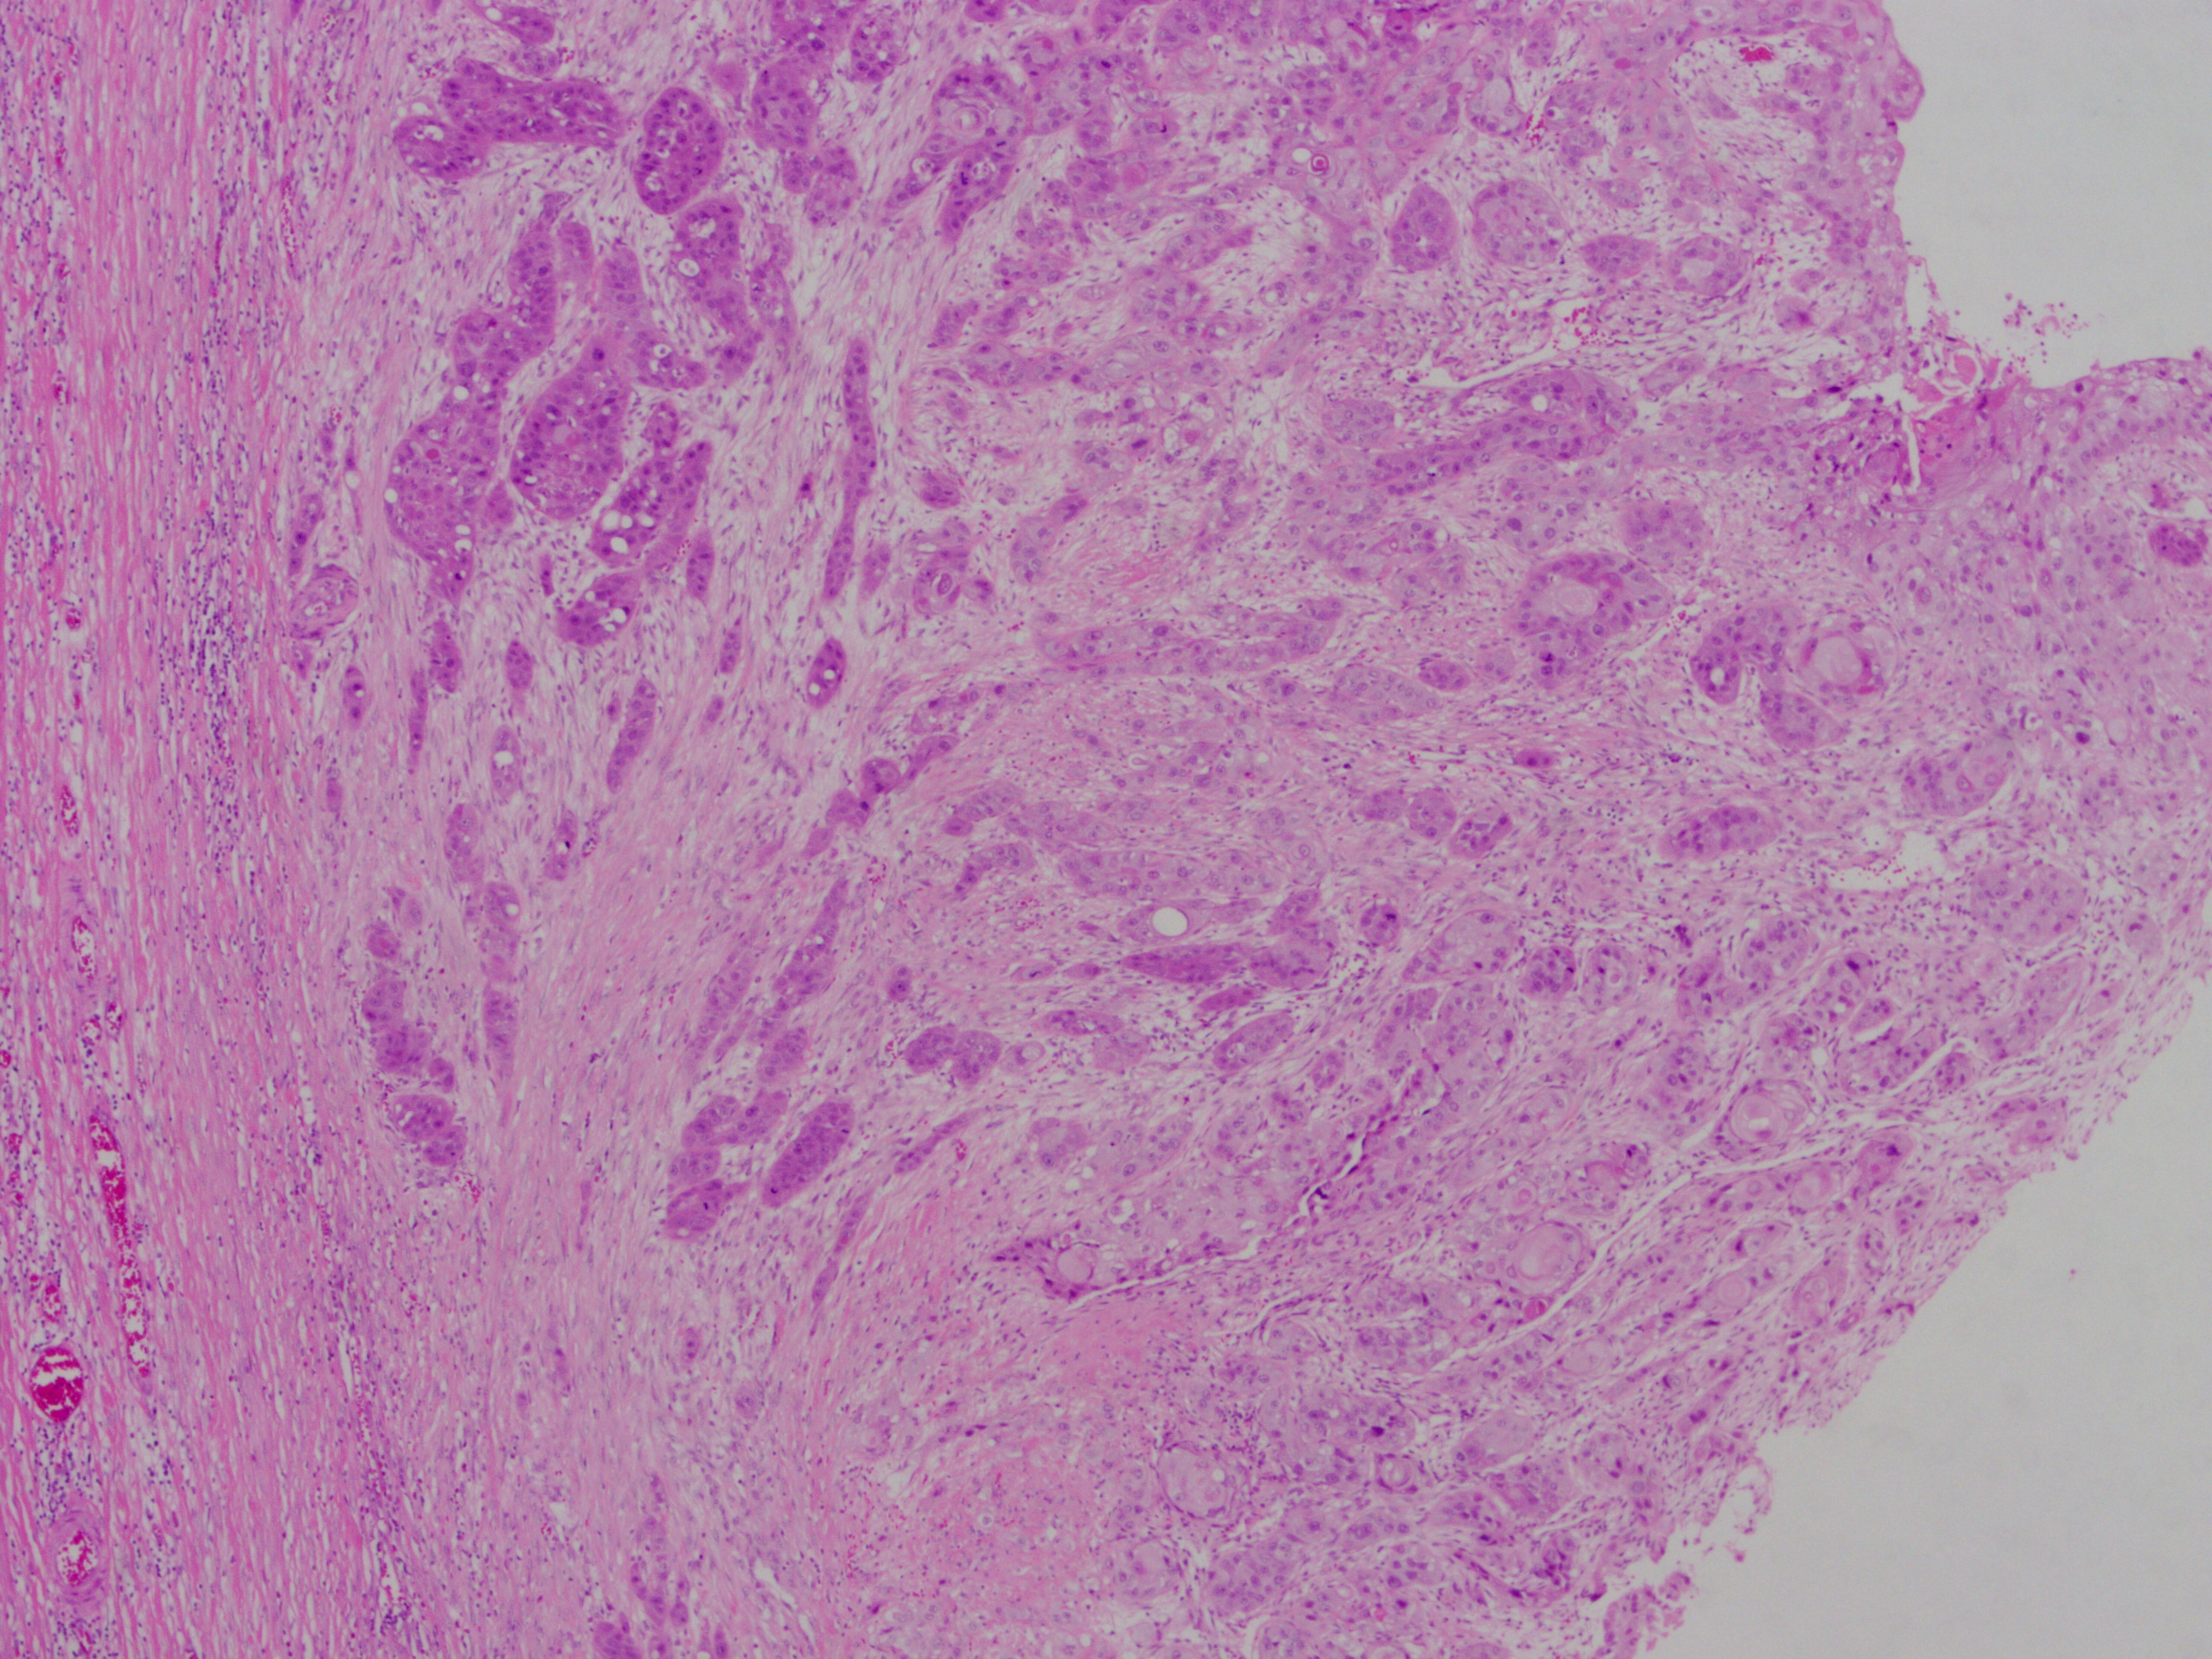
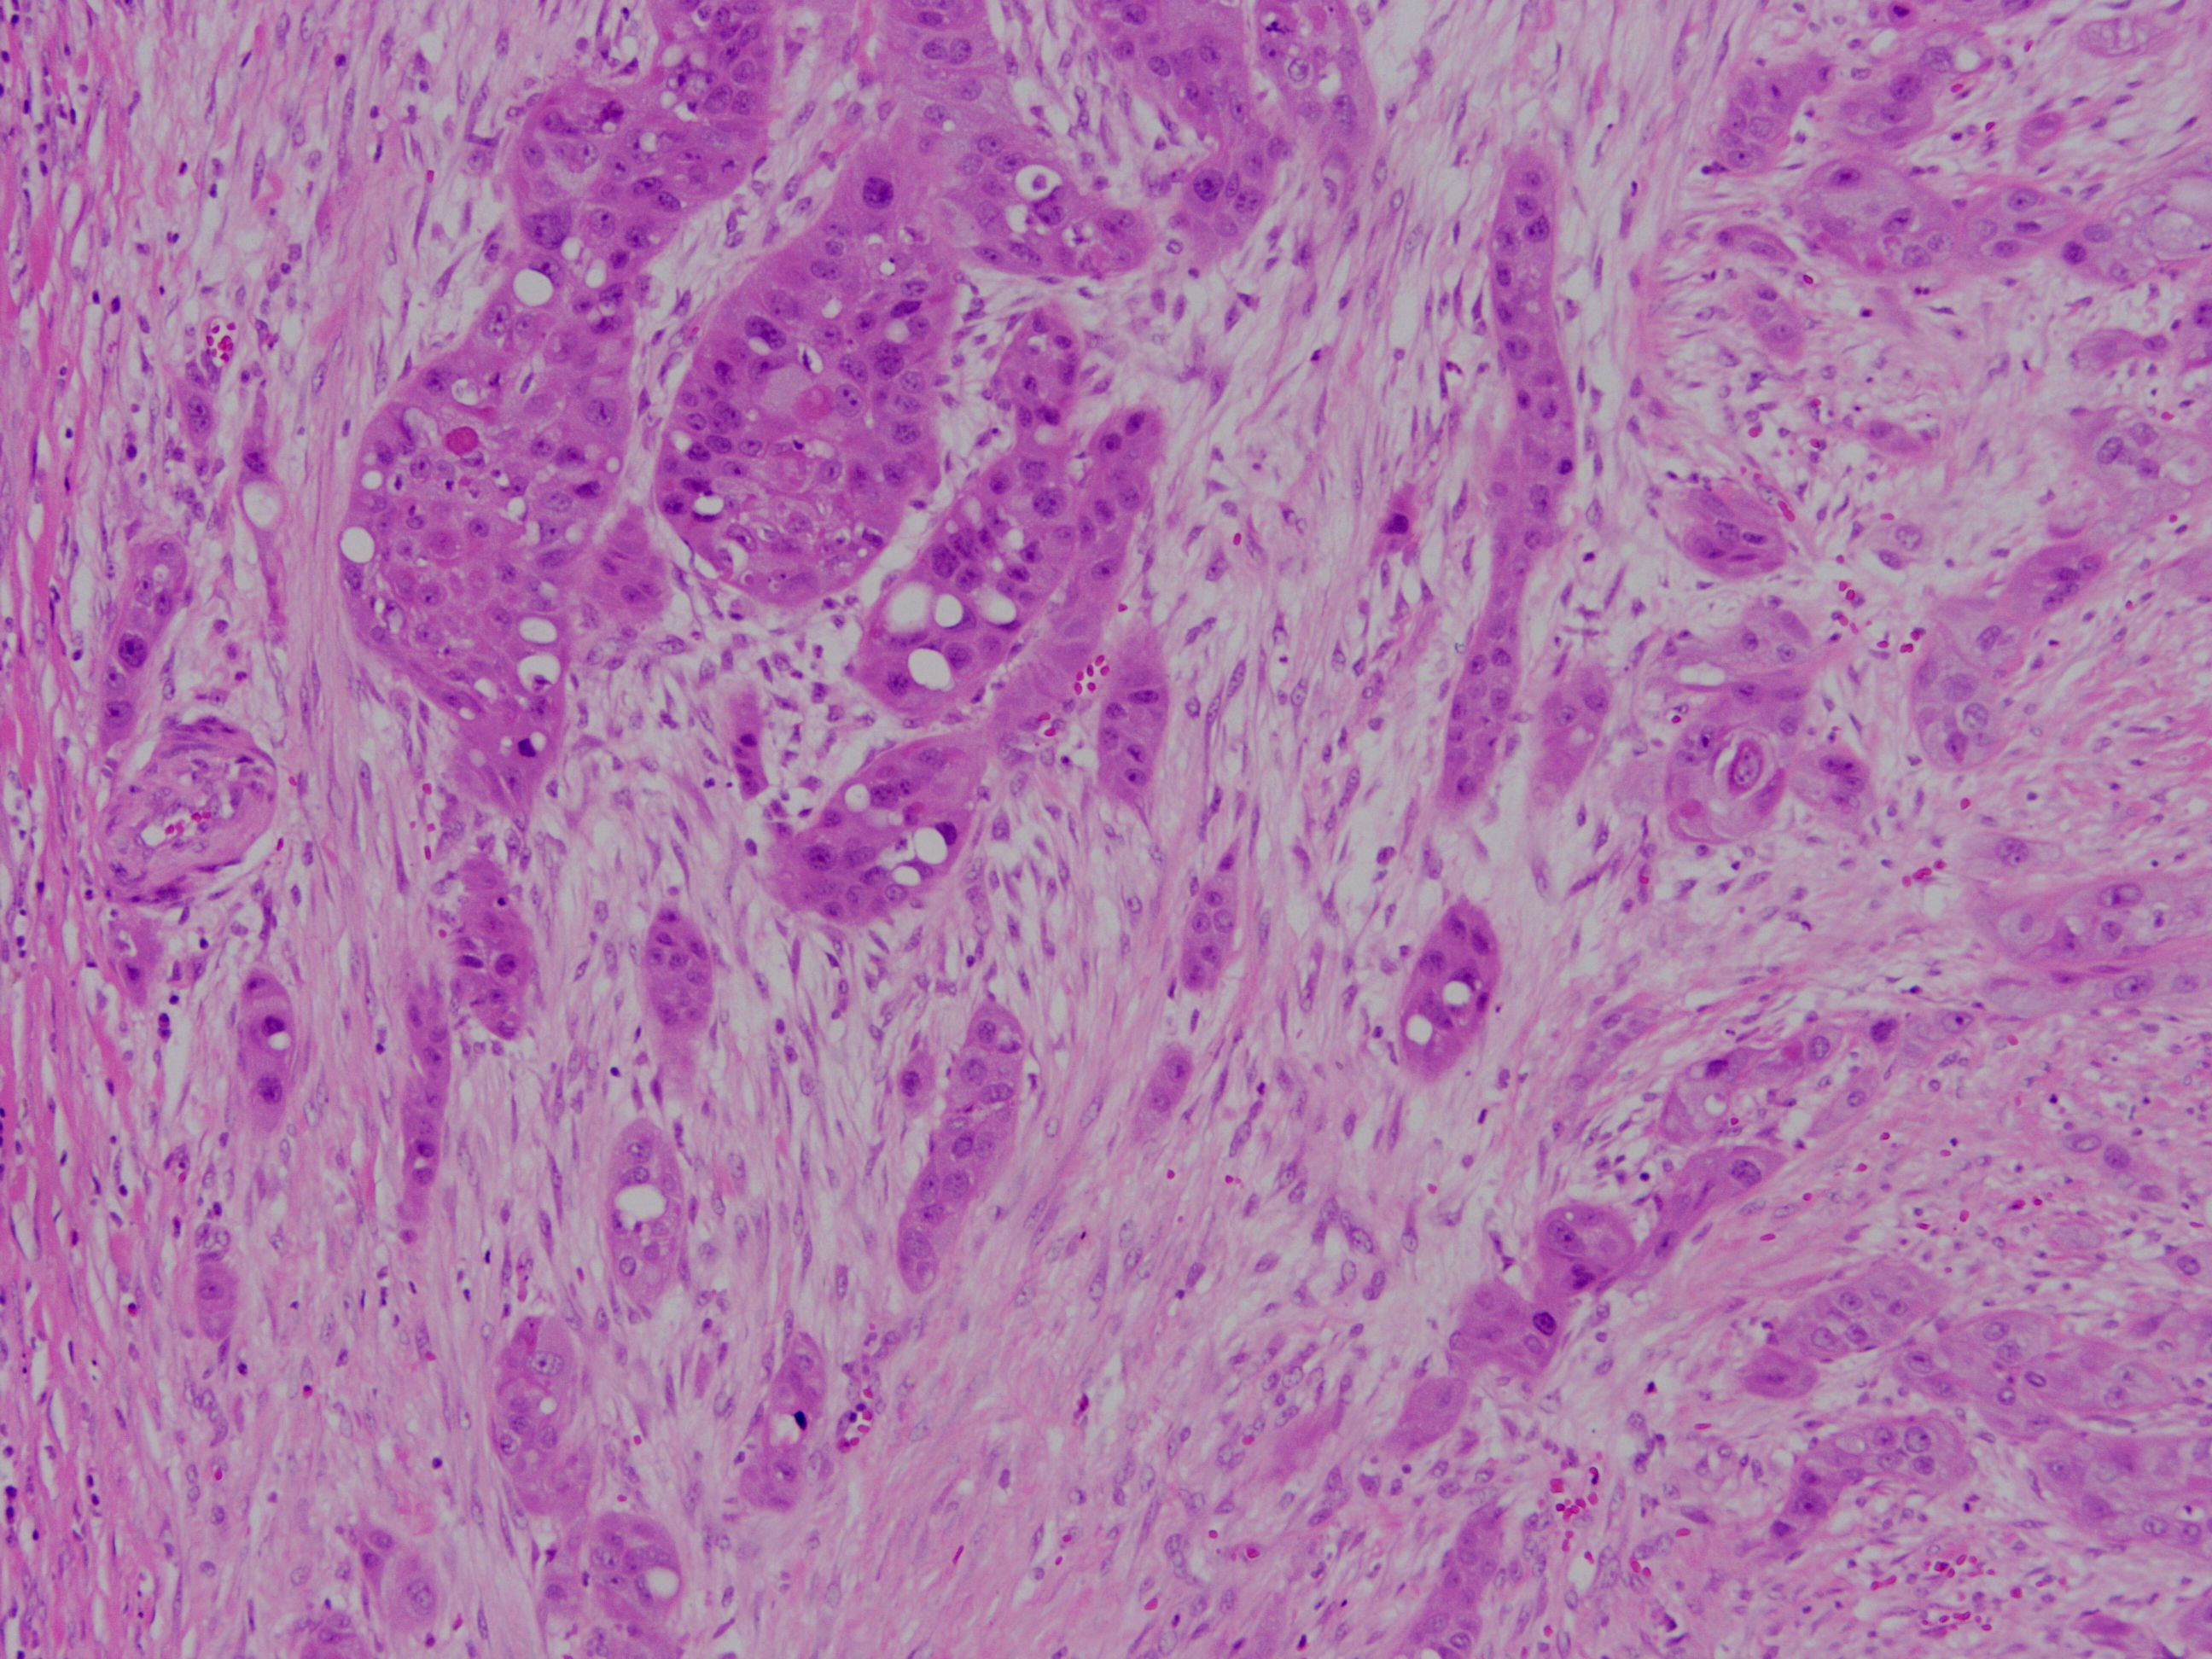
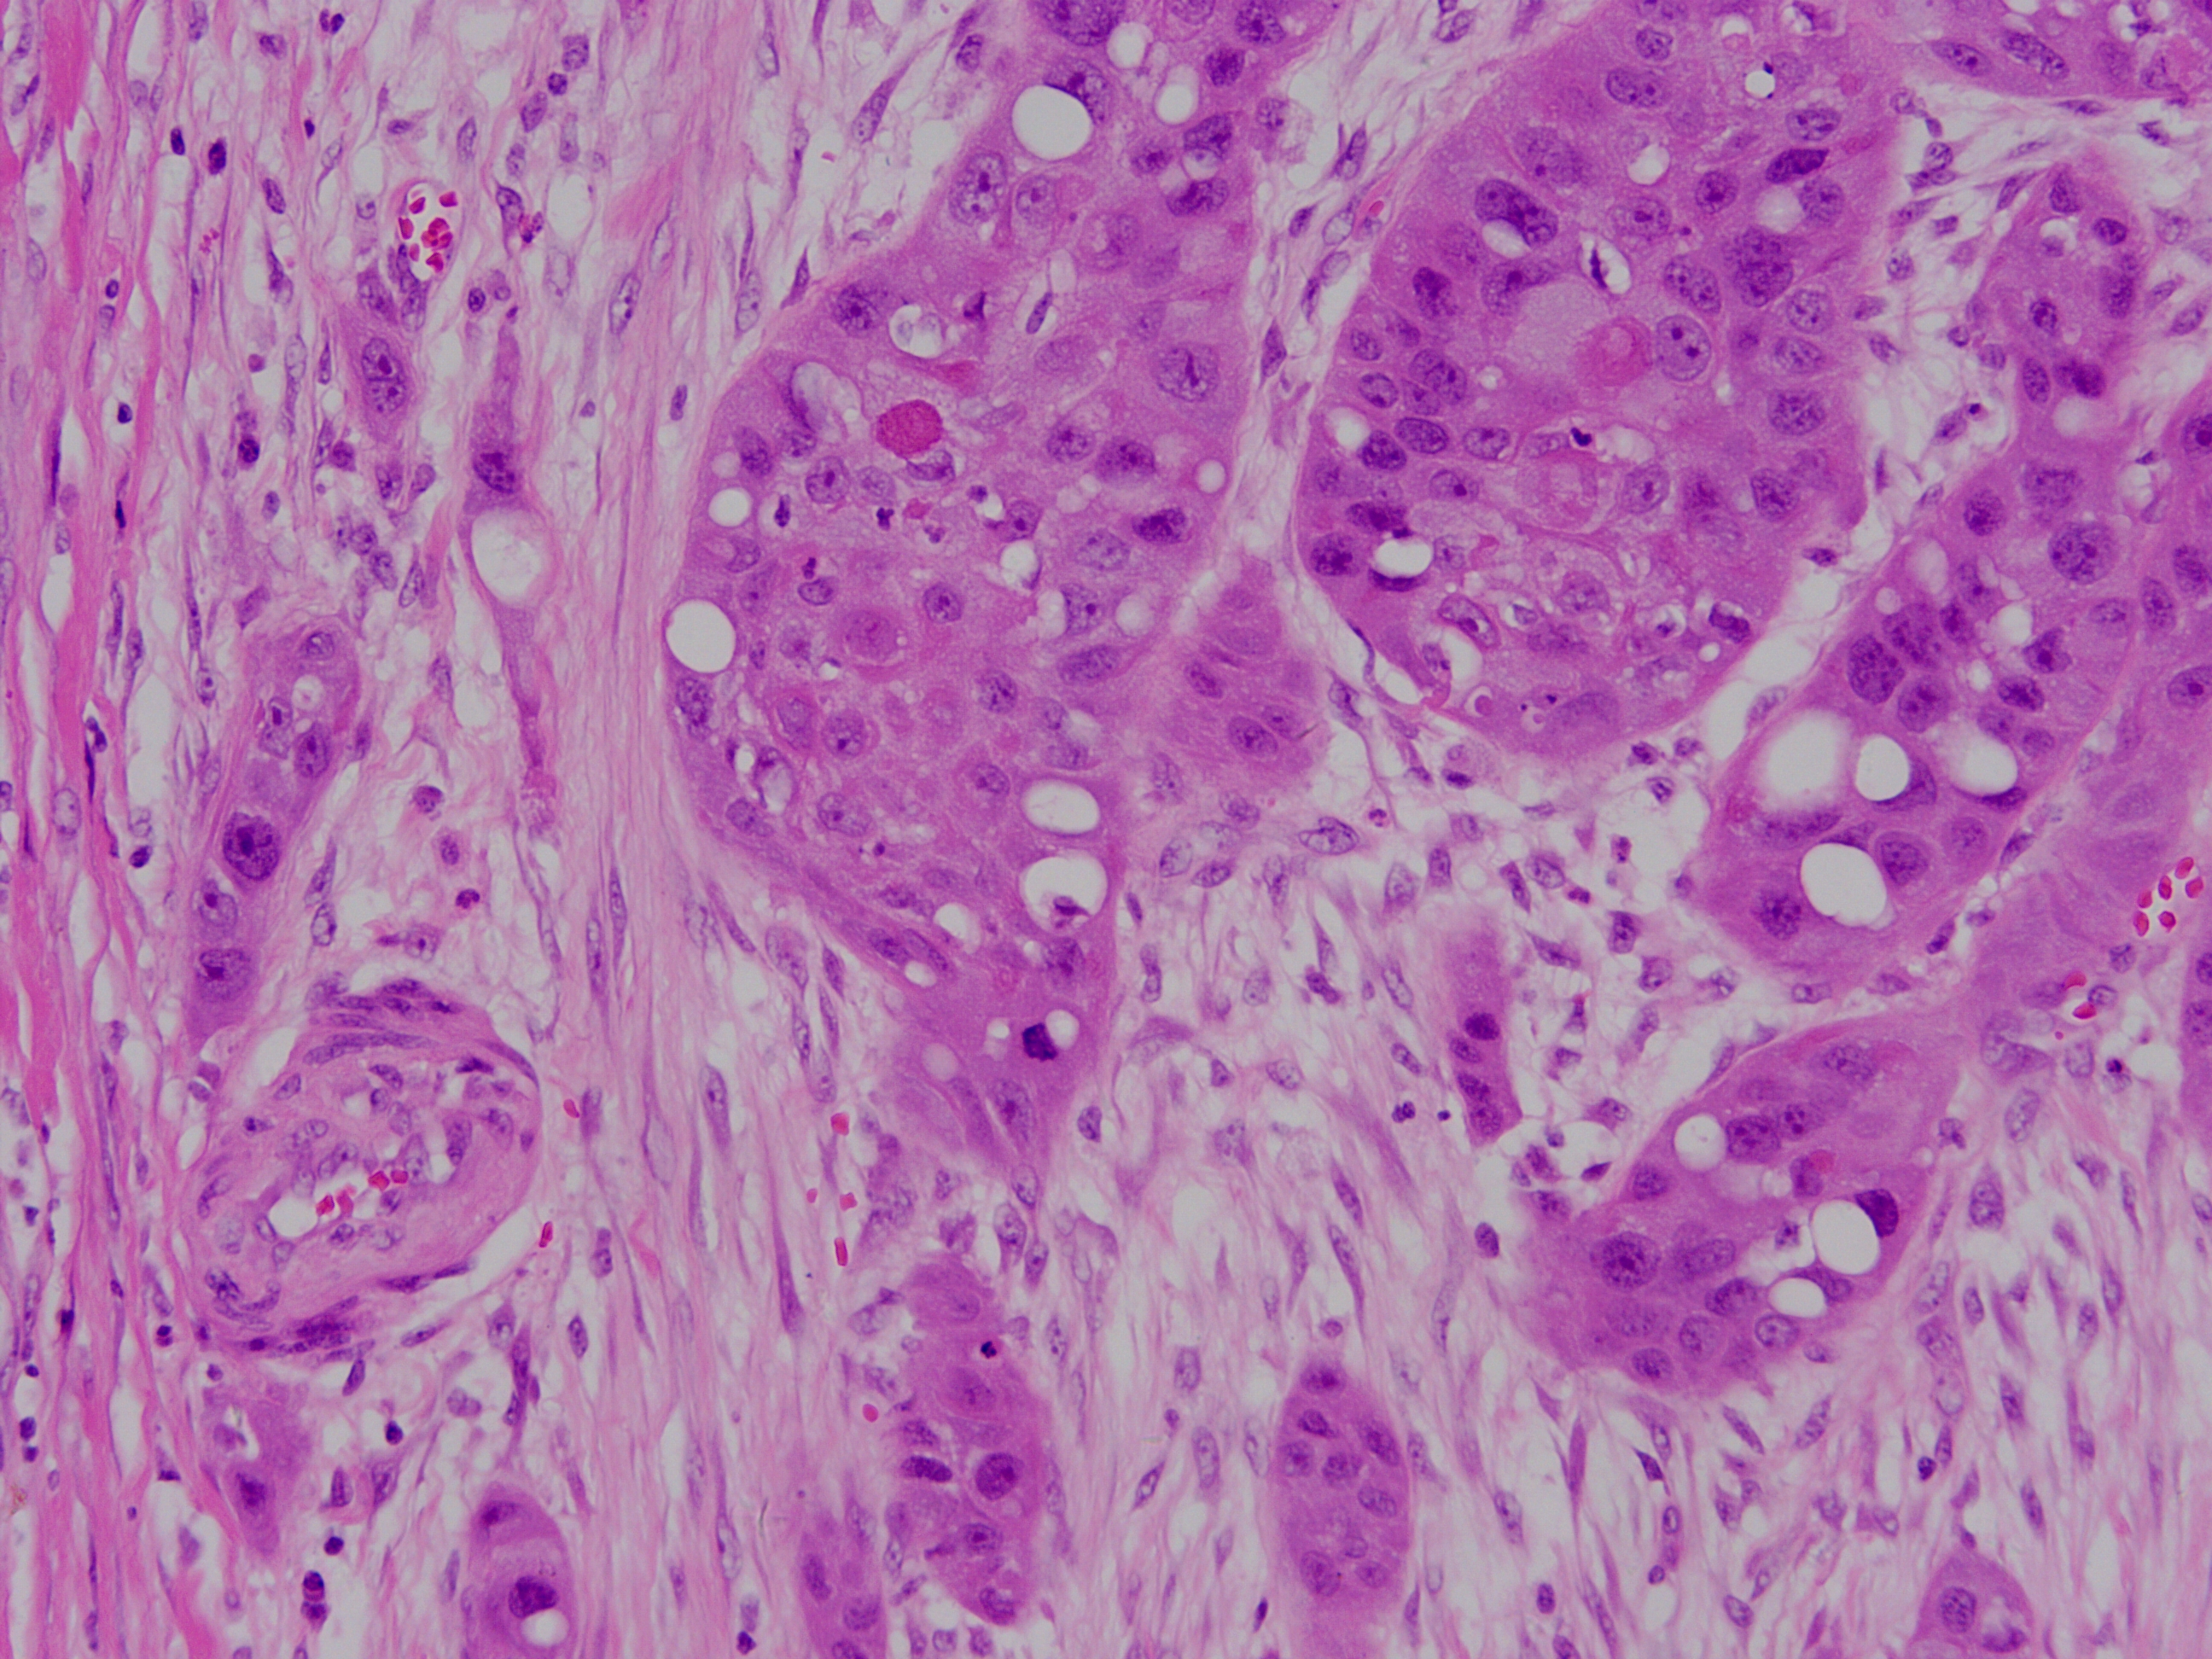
Paraffin section from the tongue, H&E: three microscope photos from the tumor using 4x, 10x and 20x objectives, in that order.
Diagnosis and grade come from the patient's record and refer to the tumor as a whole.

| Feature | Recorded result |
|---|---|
| Diagnosis | squamous cell carcinoma |
| Differentiation | well differentiated |